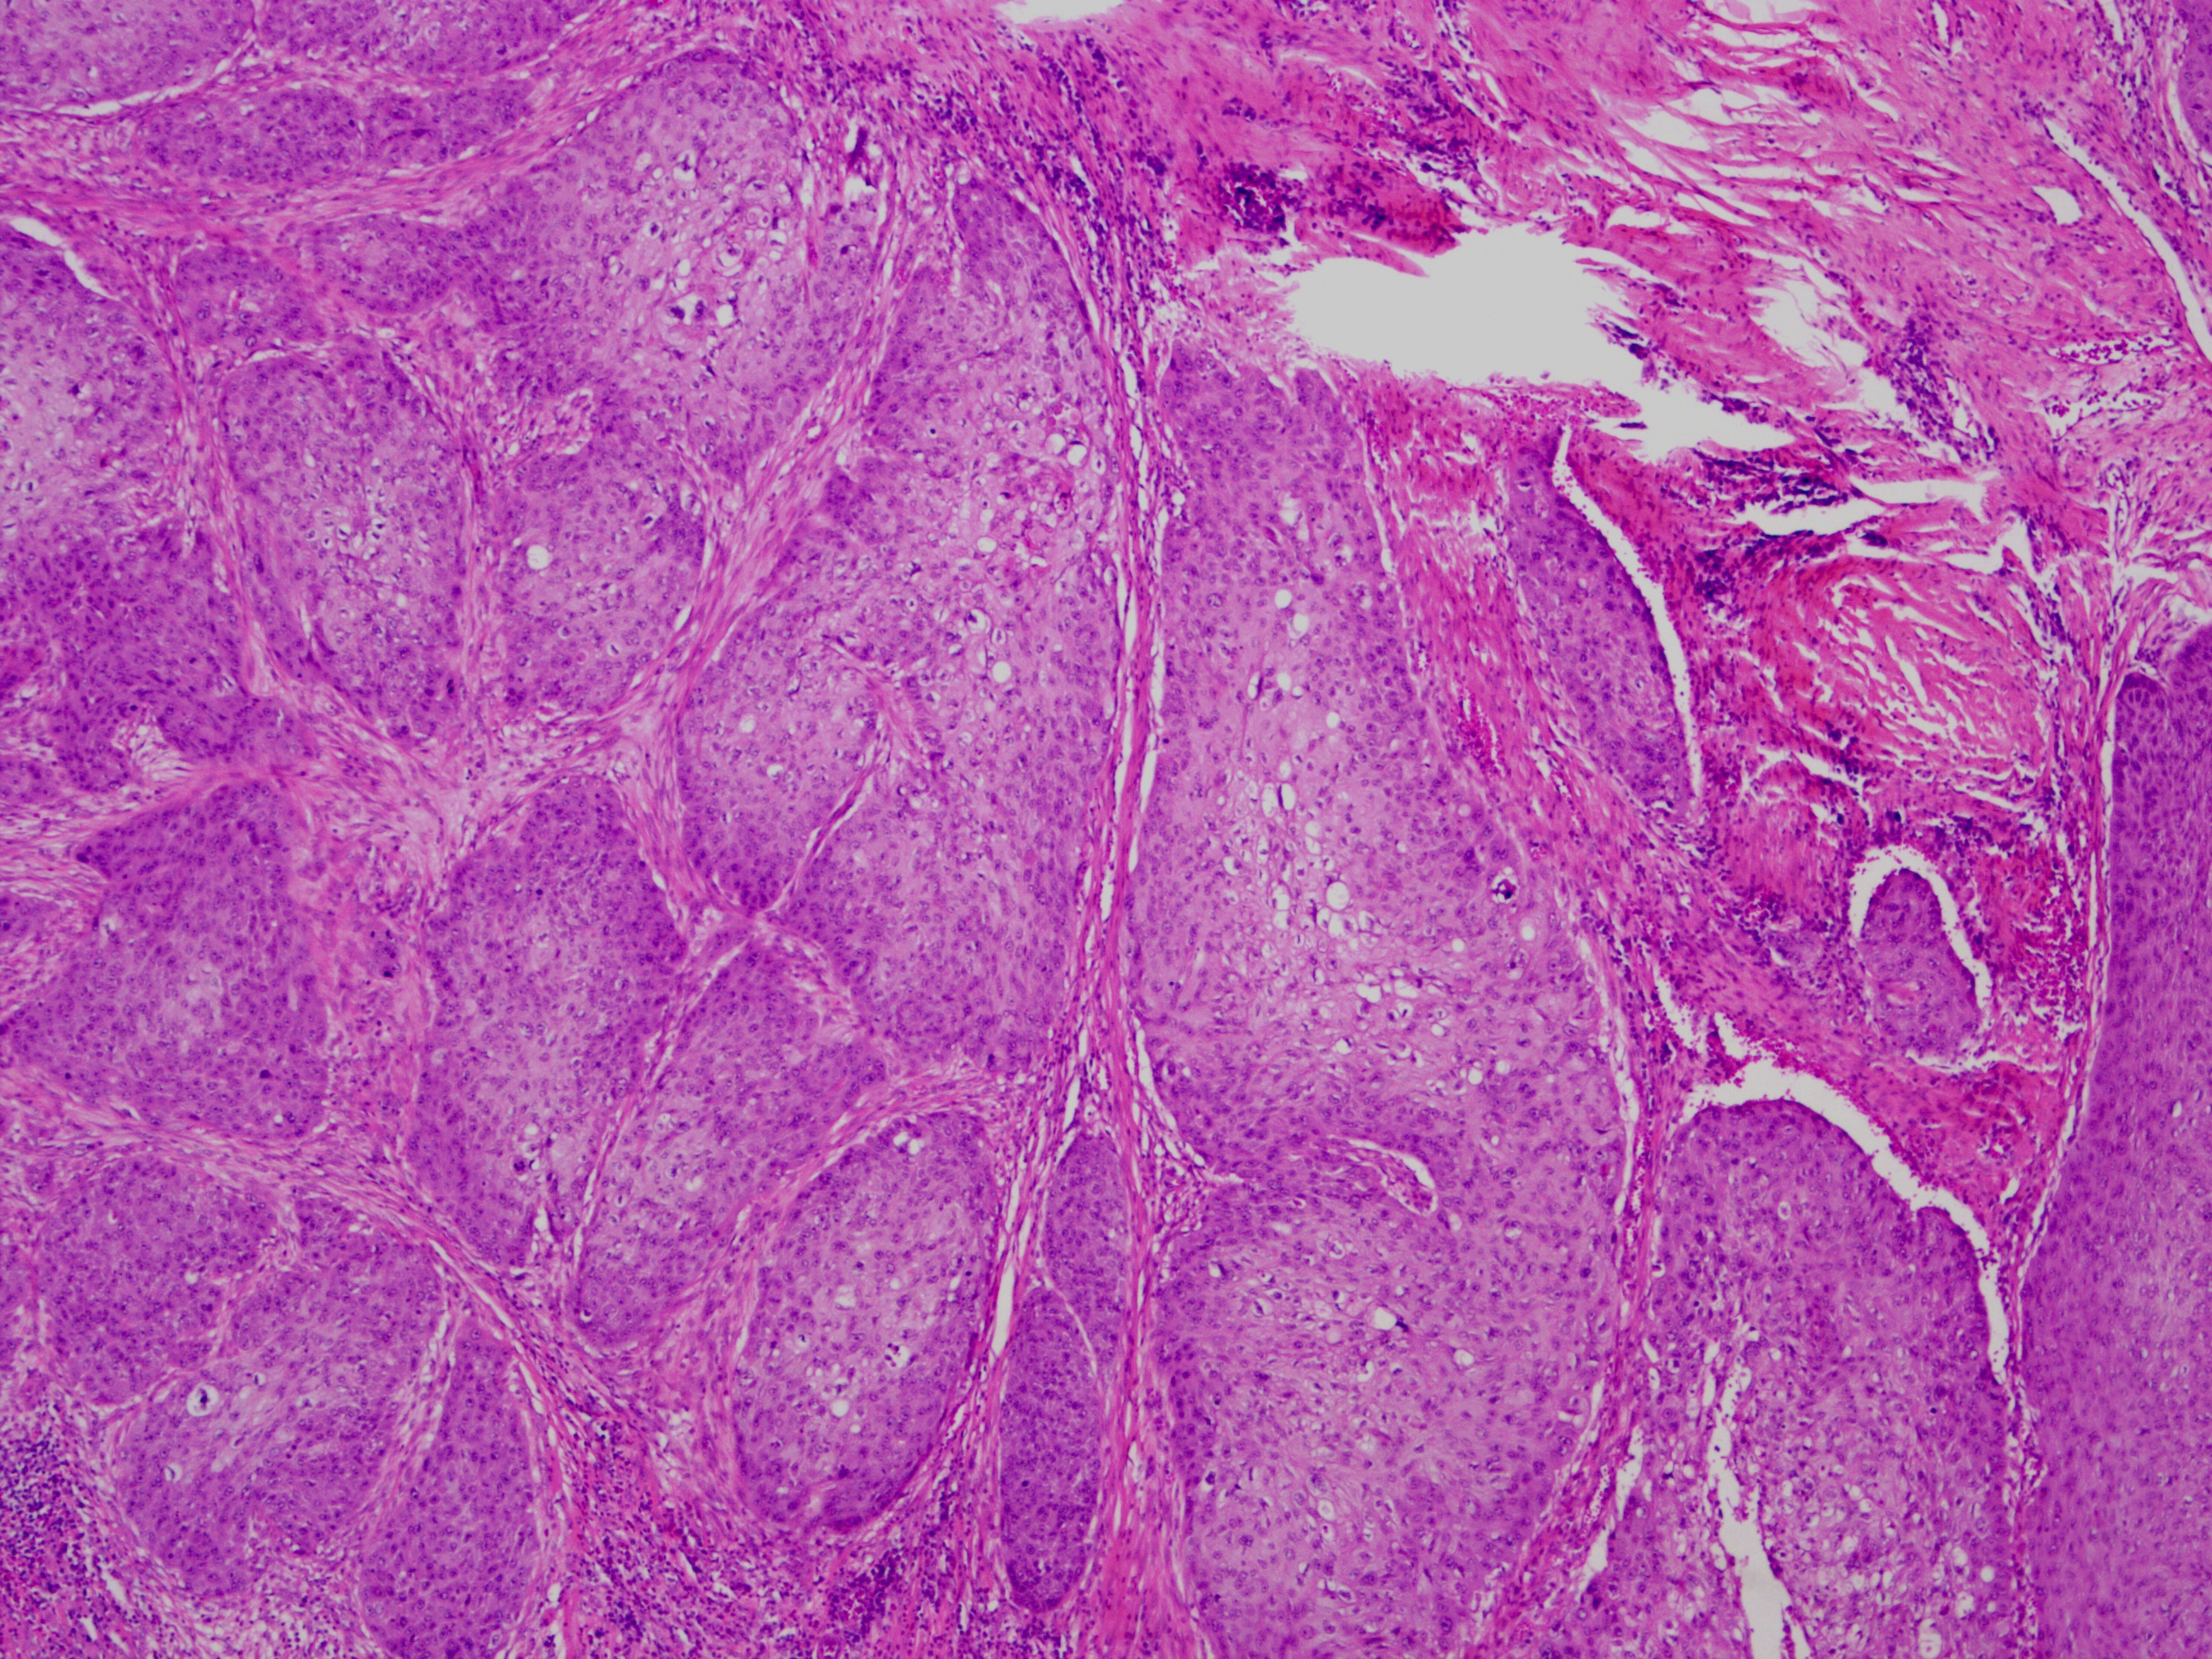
Figure 1. H&E, 4x objective.
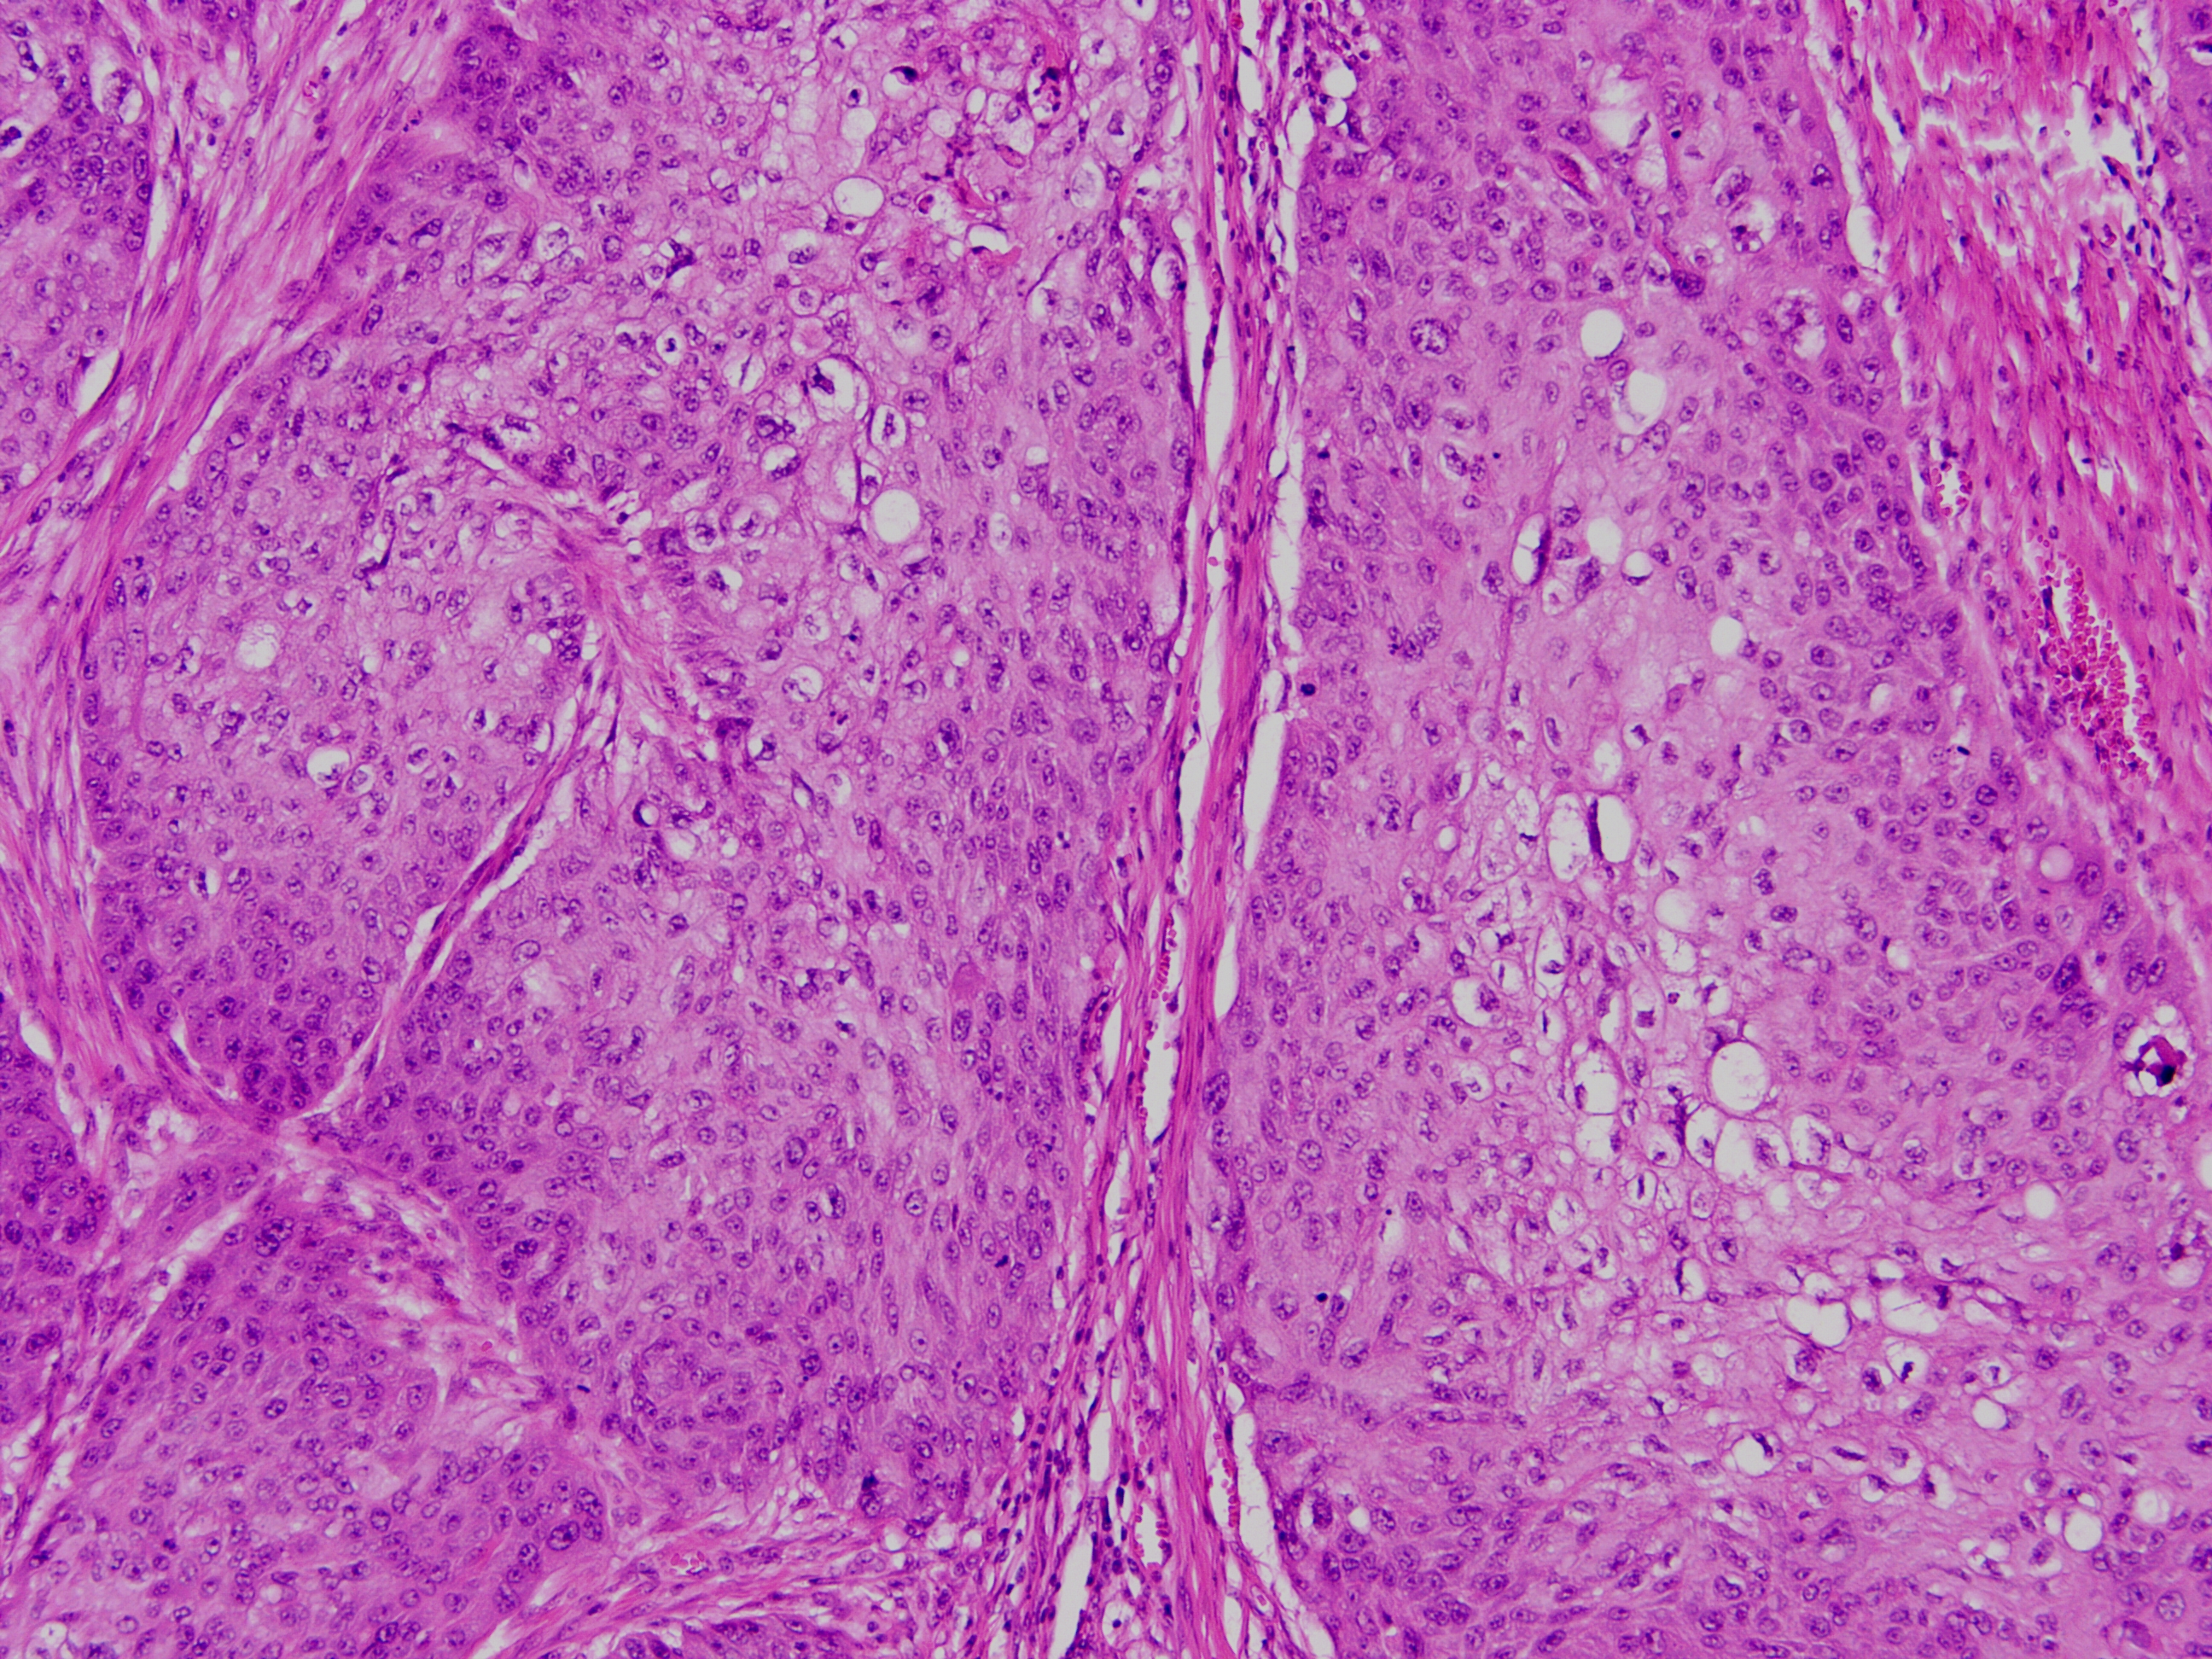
Figure 2. H&E, 10x objective.
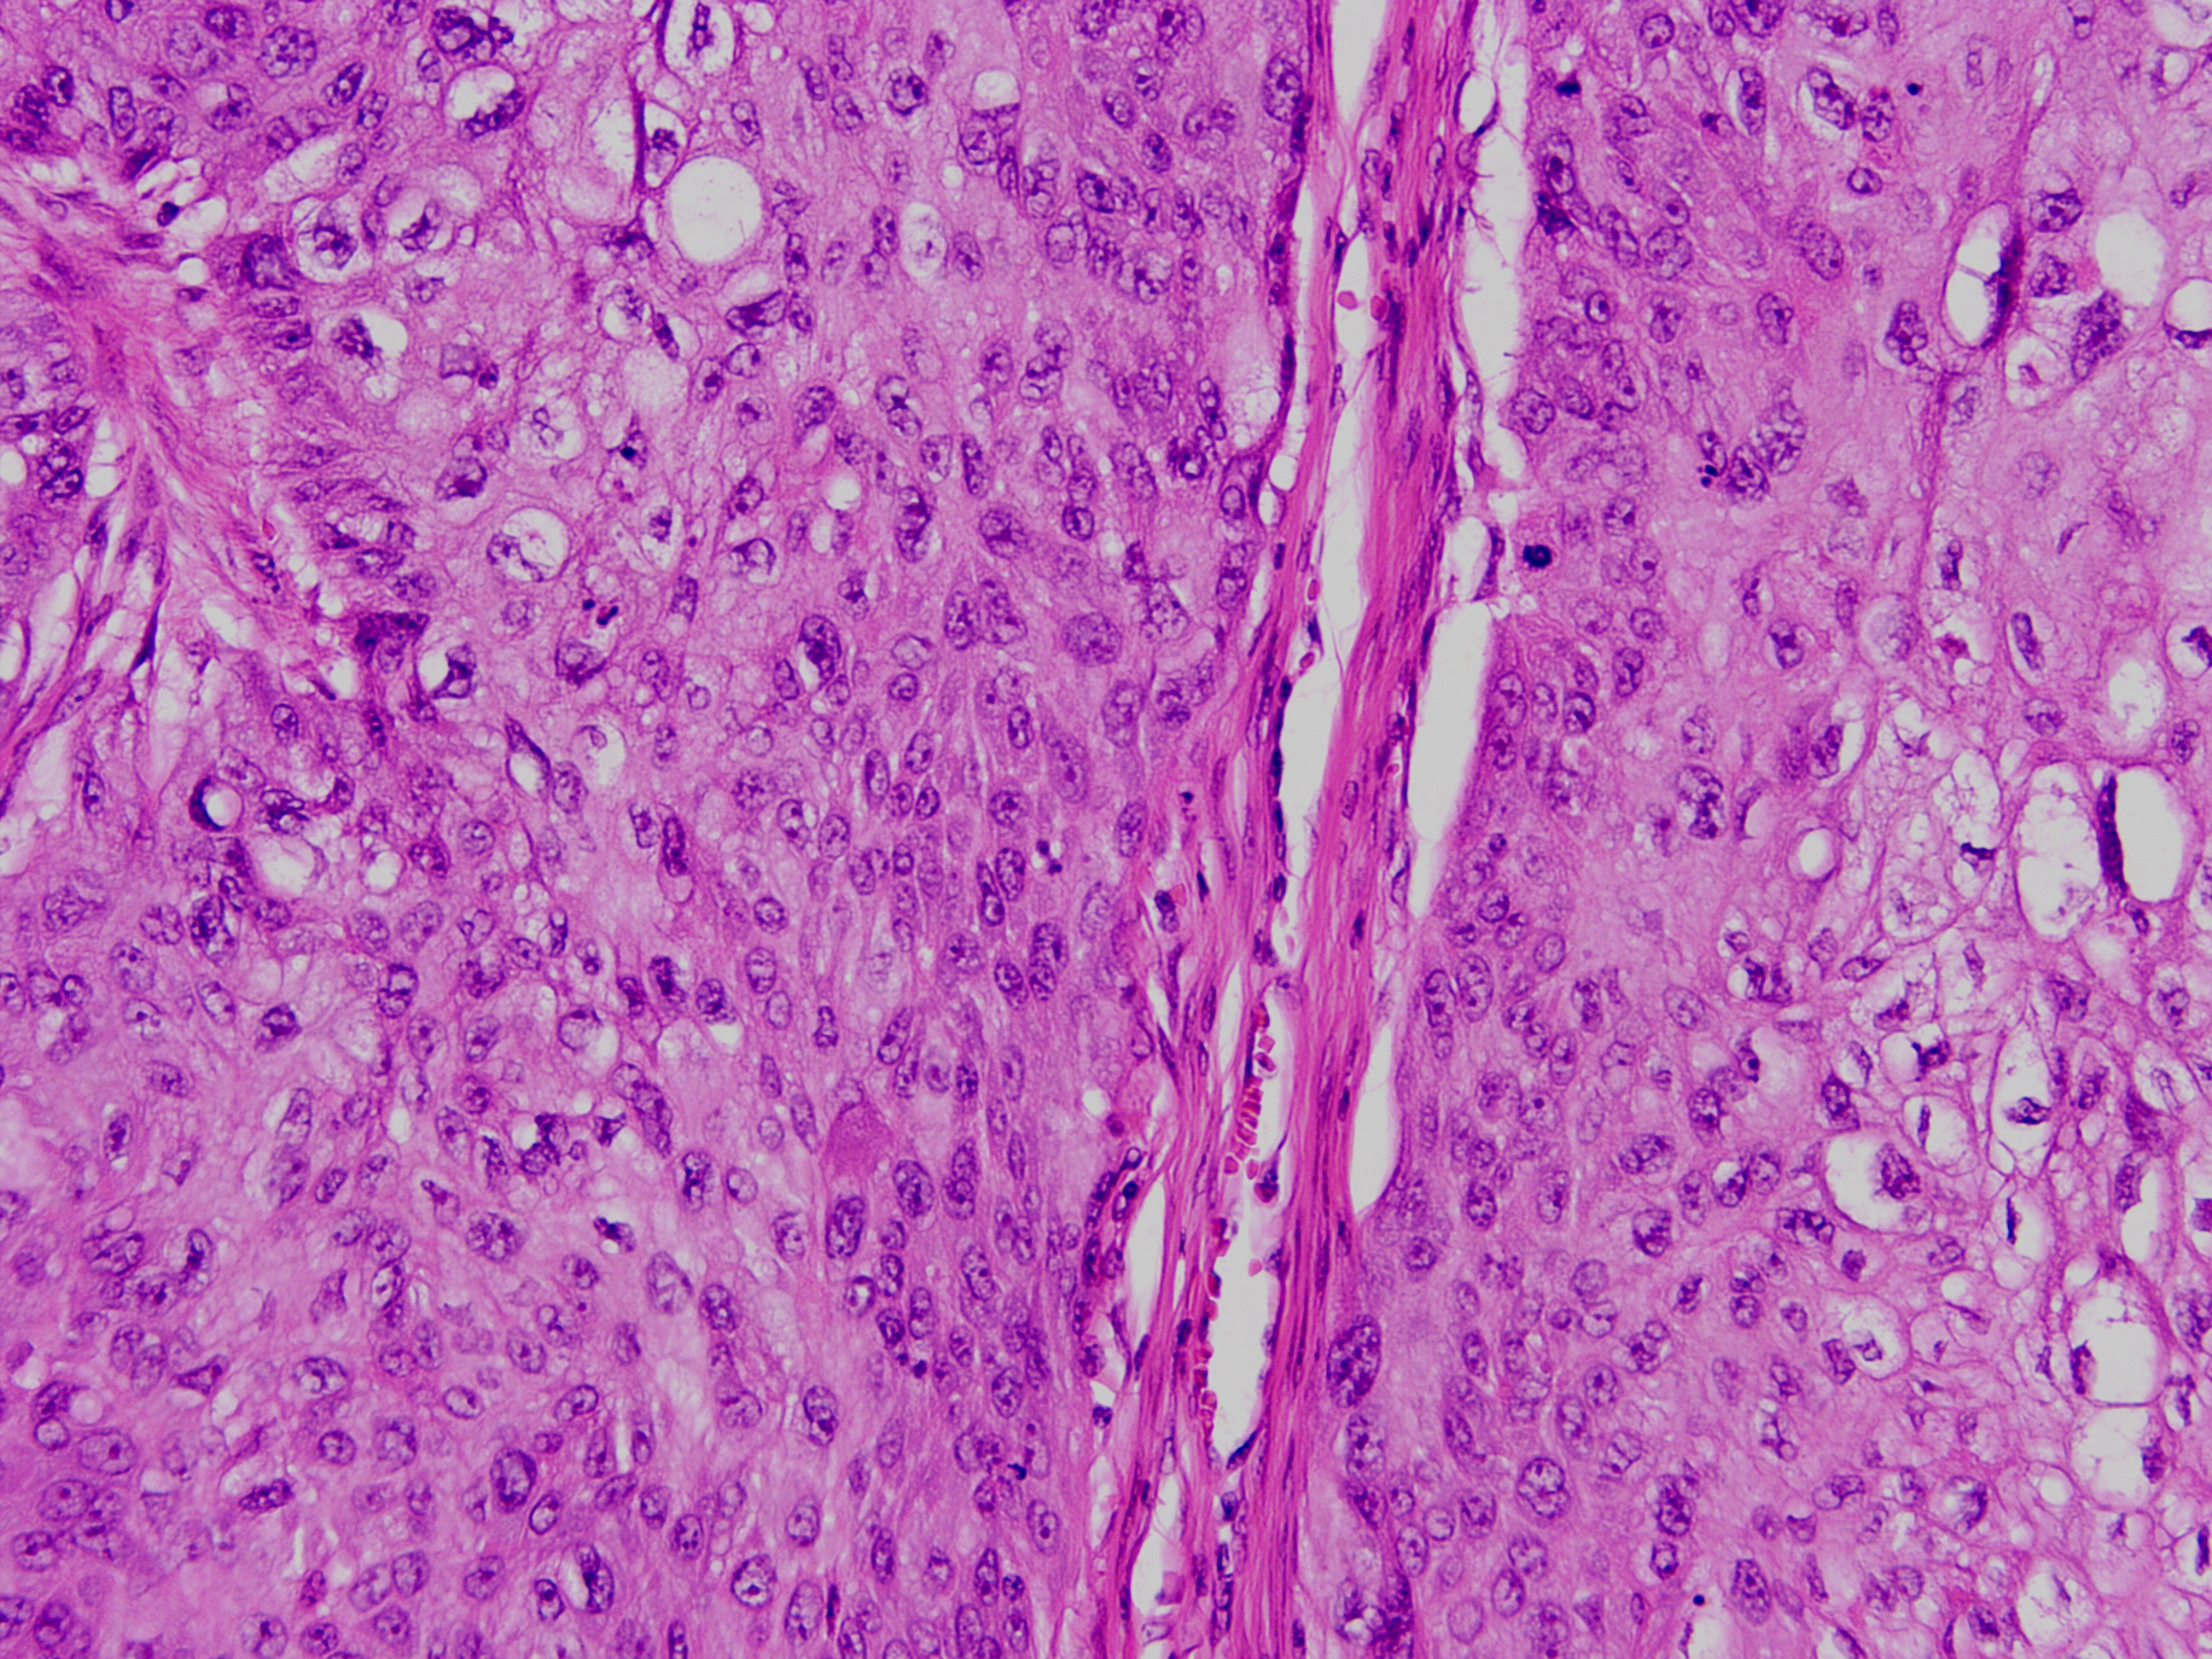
Figure 3. H&E, 20x objective.
H&E section from the tongue showing the central part of the tumor.
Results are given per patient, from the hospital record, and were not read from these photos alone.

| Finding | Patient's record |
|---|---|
| Diagnosis | oral squamous cell carcinoma |
| Histologic grade | moderately differentiated |
| Perineural invasion | not recorded |
| Vascular invasion | not recorded |
| Lymph node metastasis | not recorded |
| Resection margin | negative |